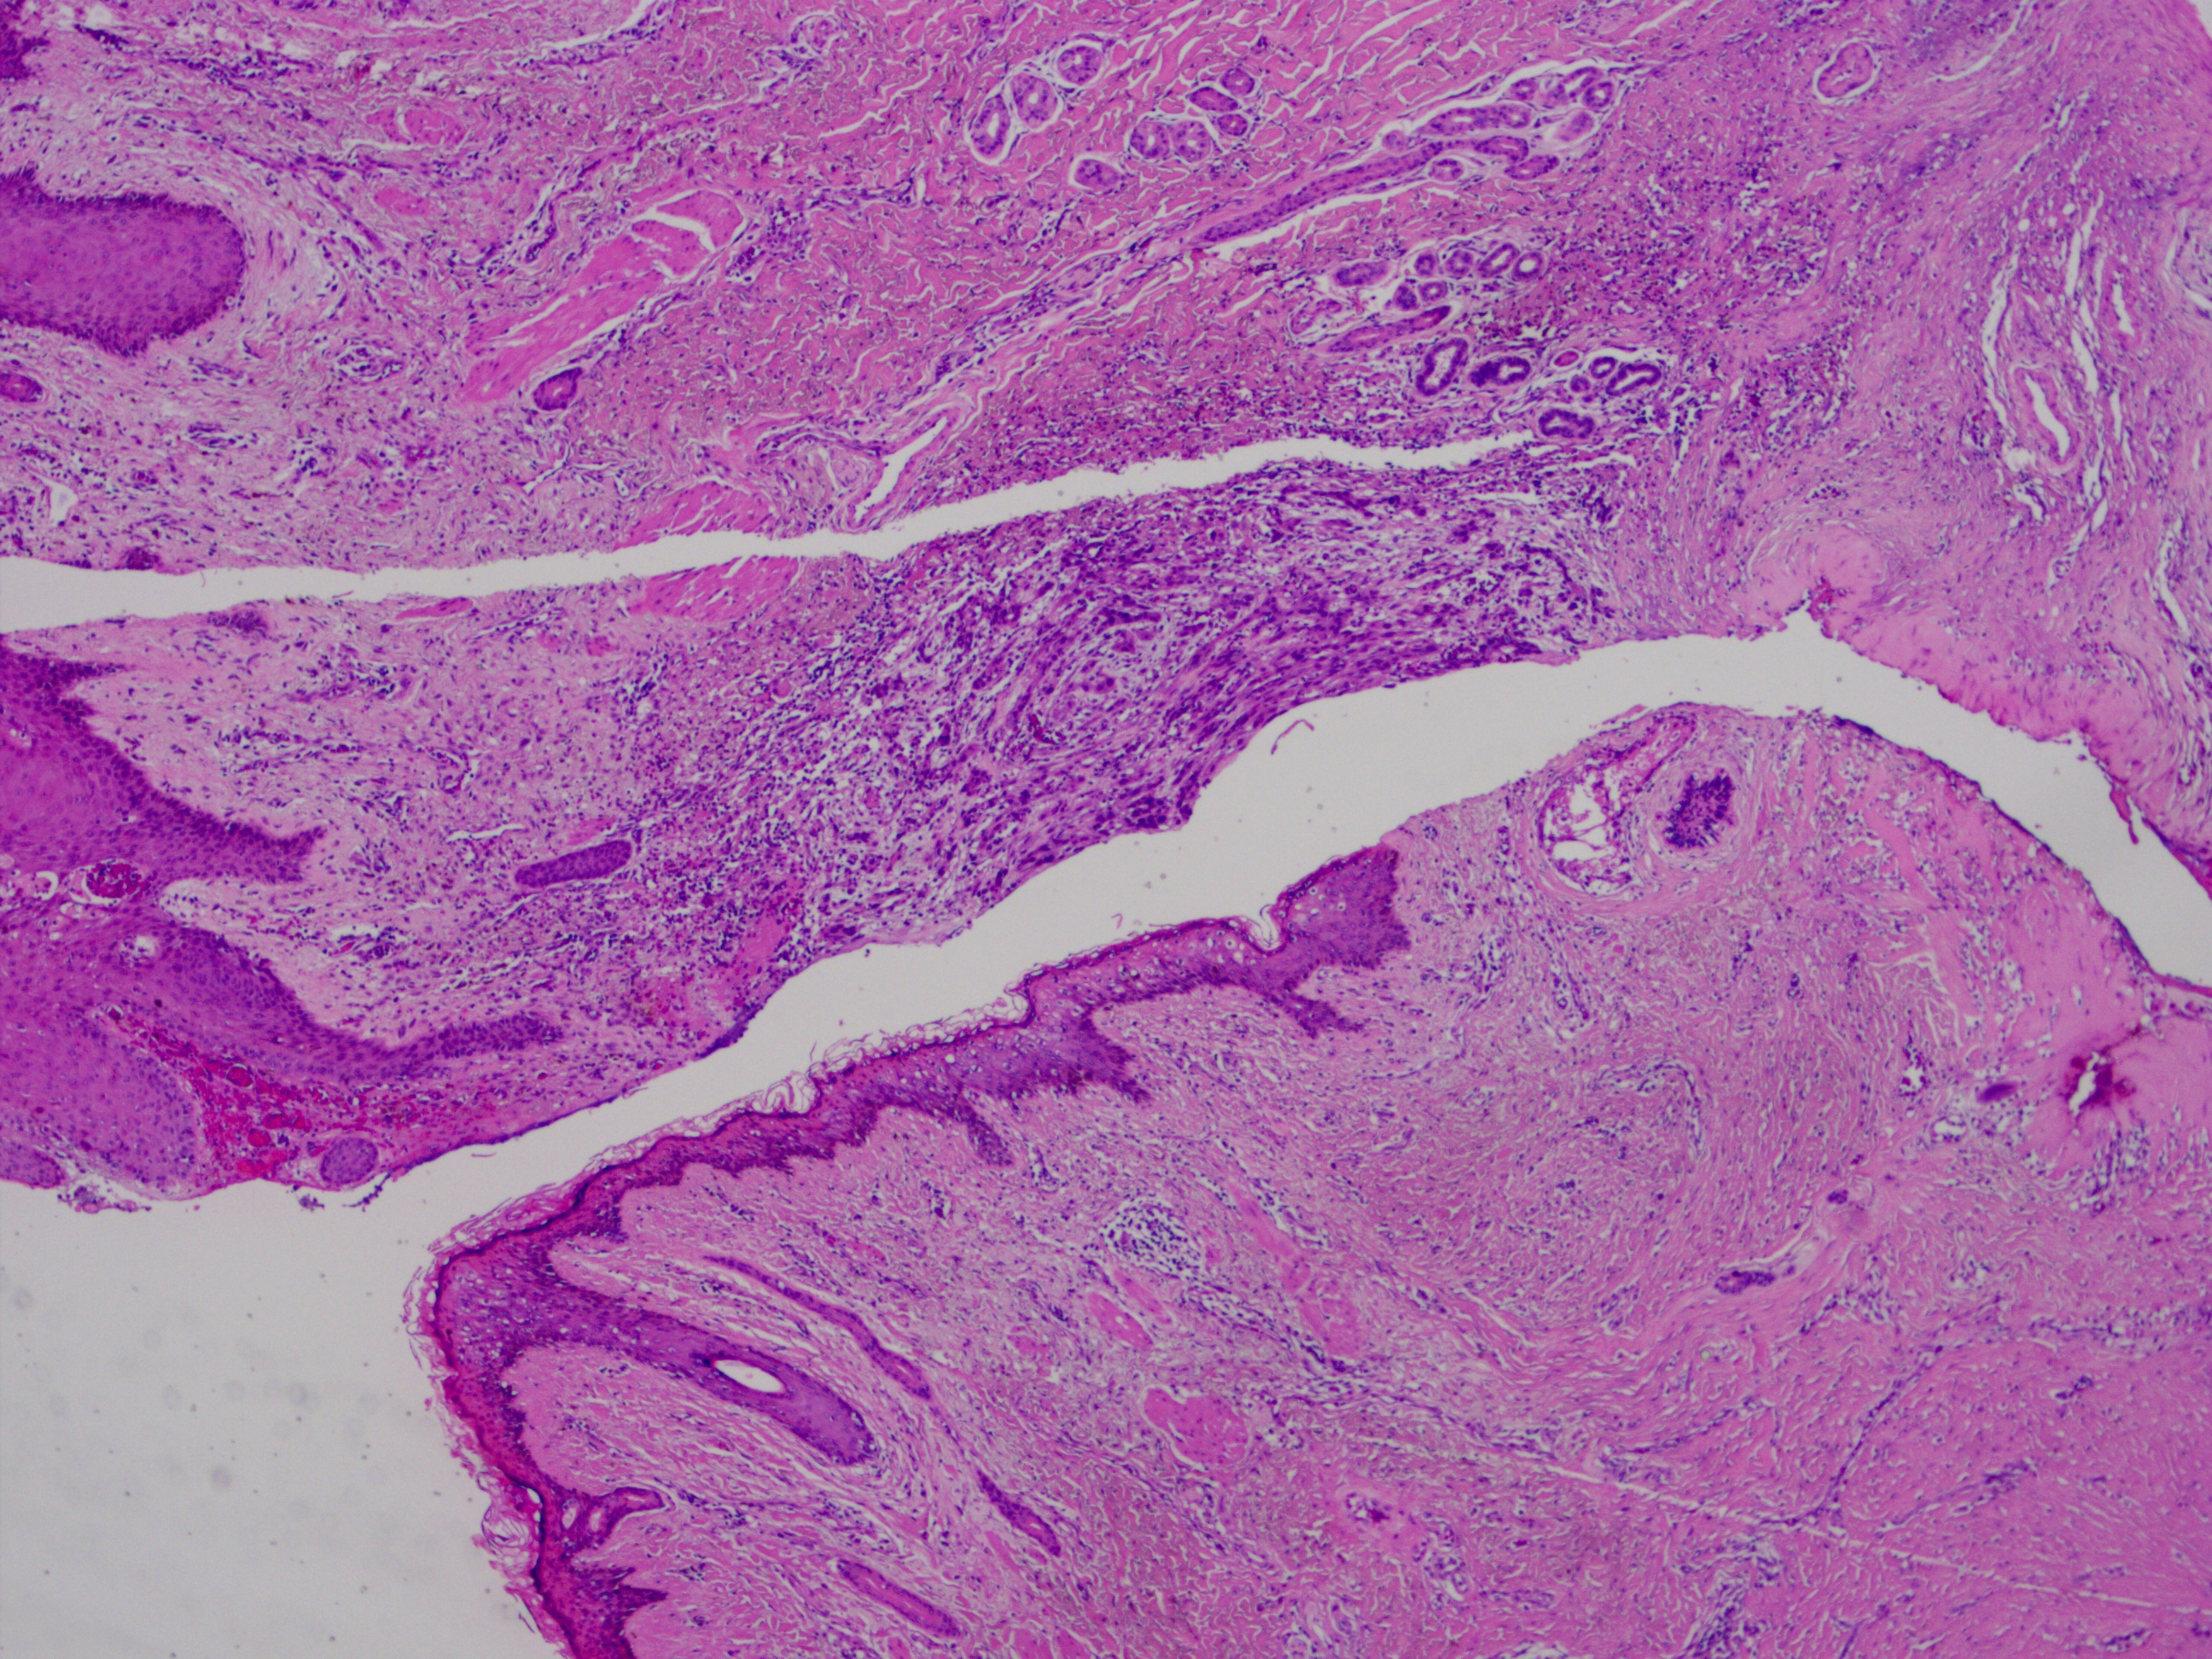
Above: ×40.
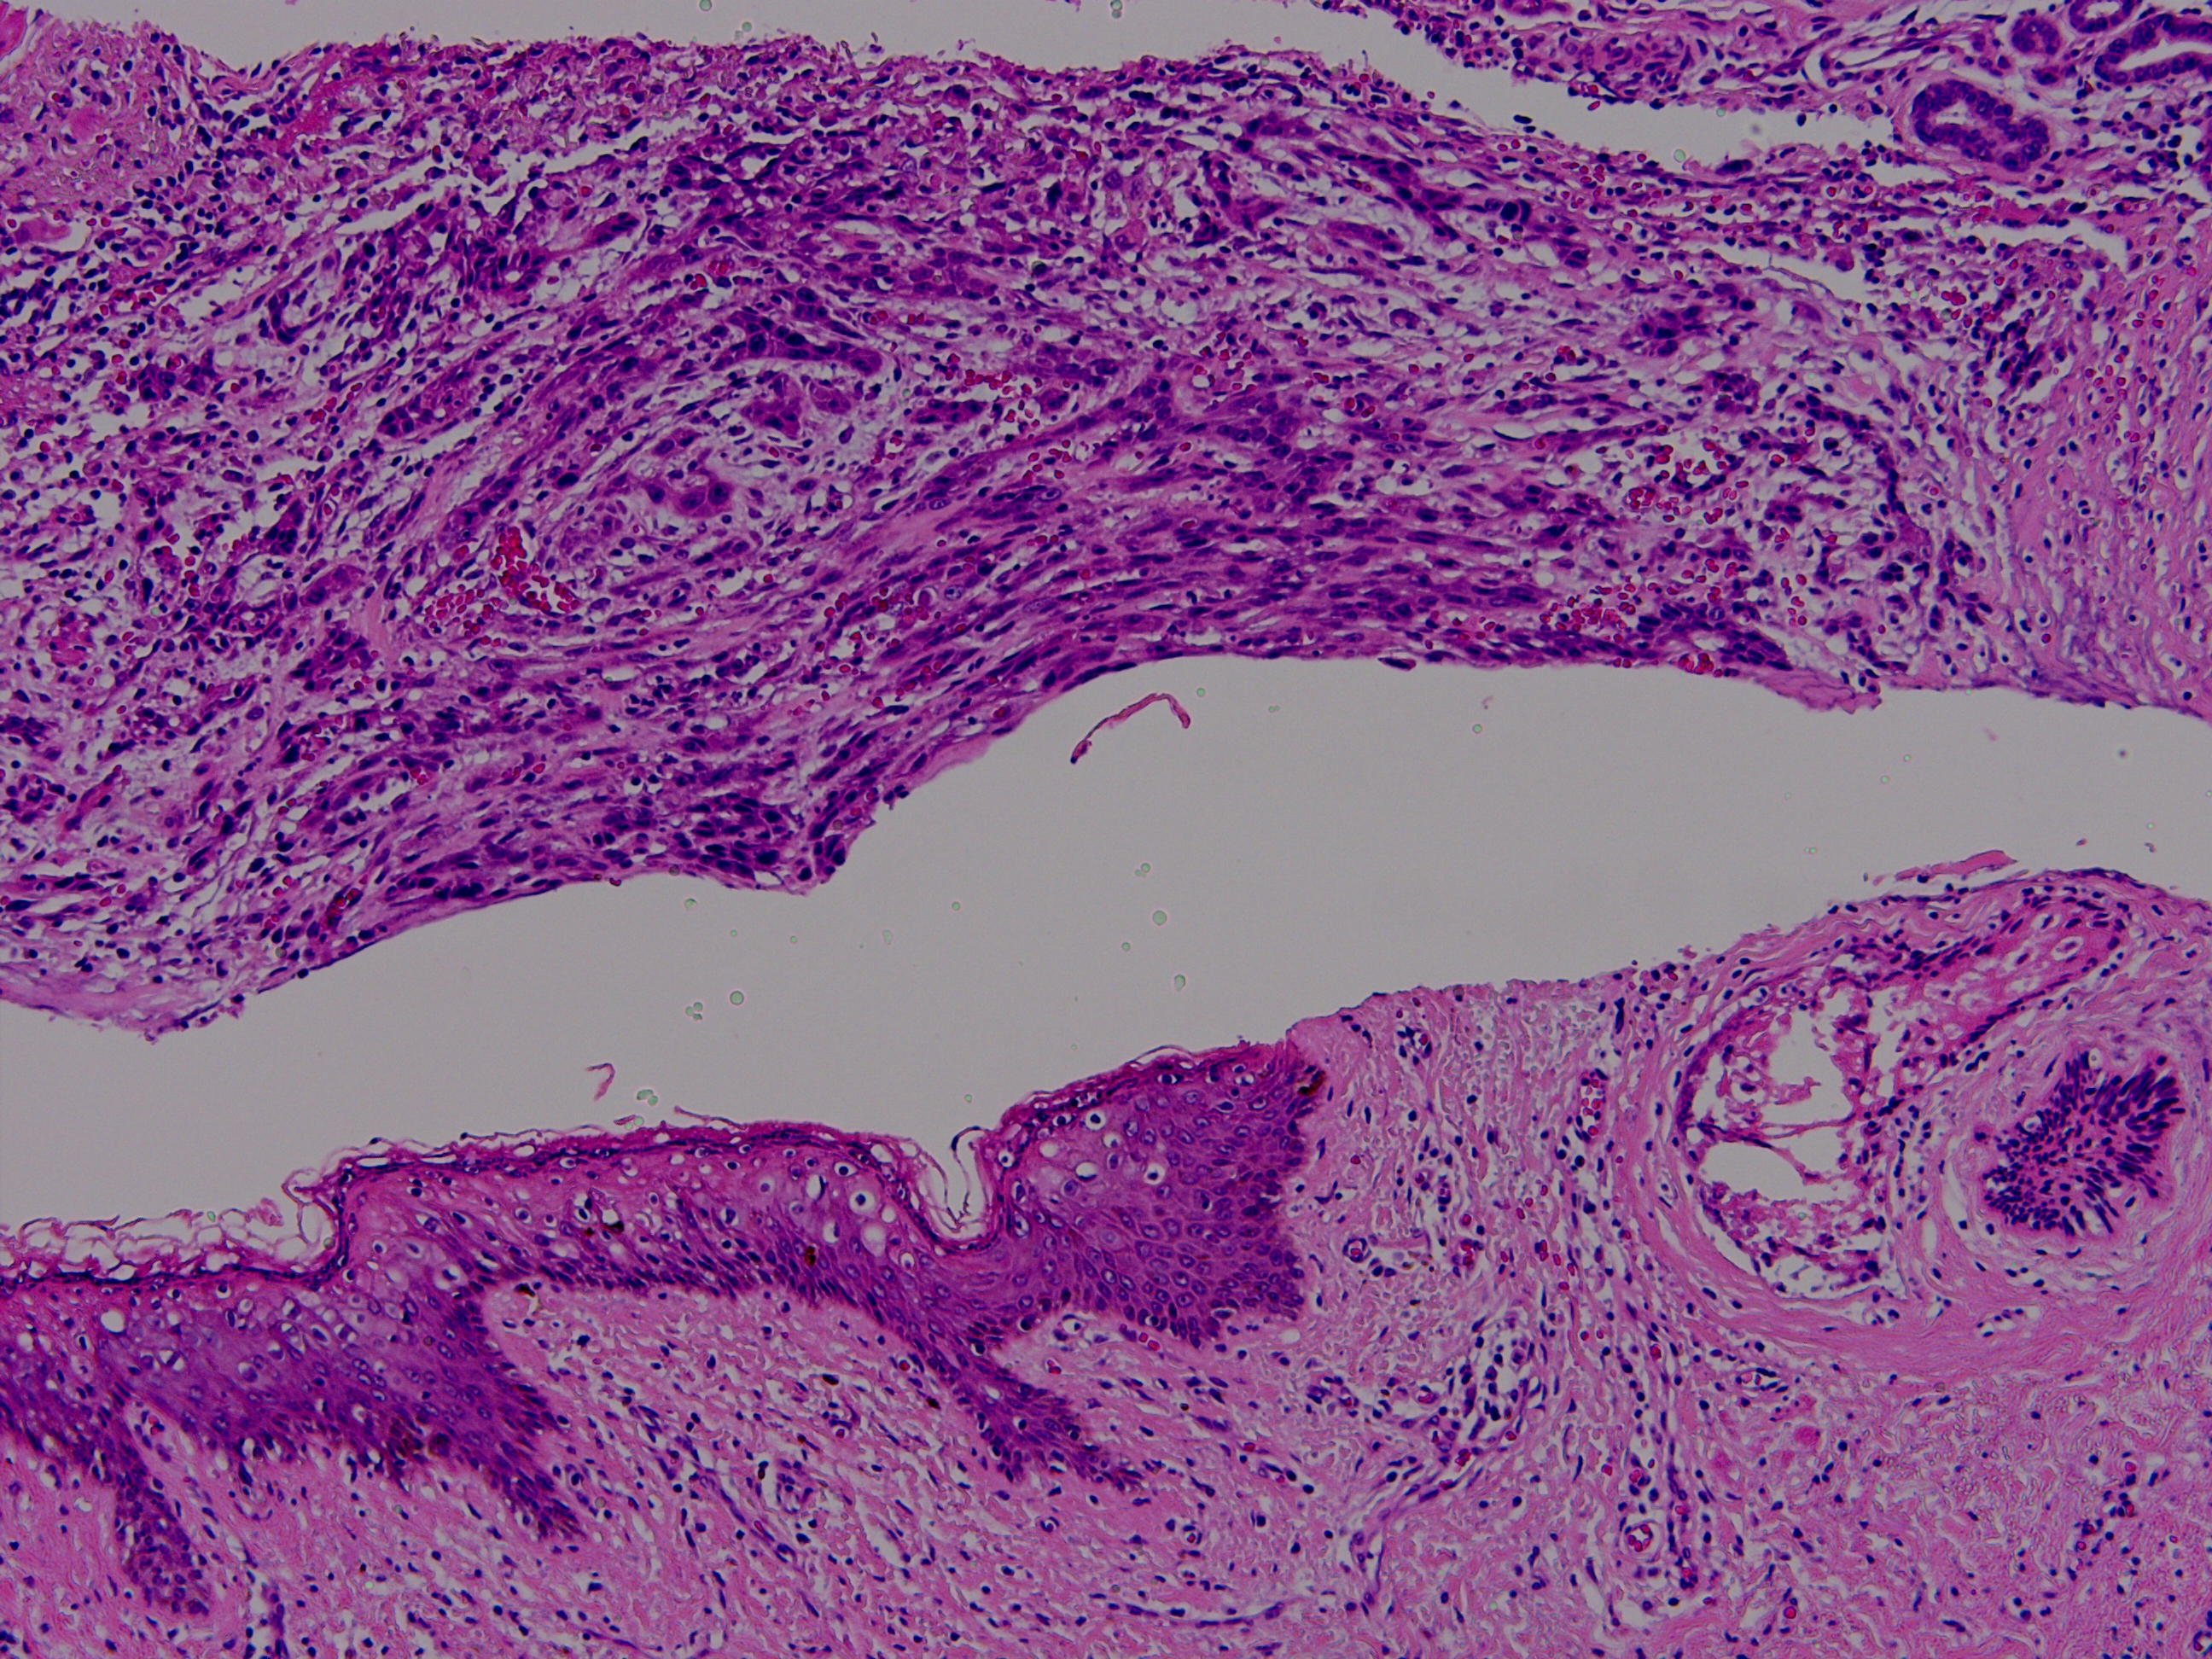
Above: ×100.
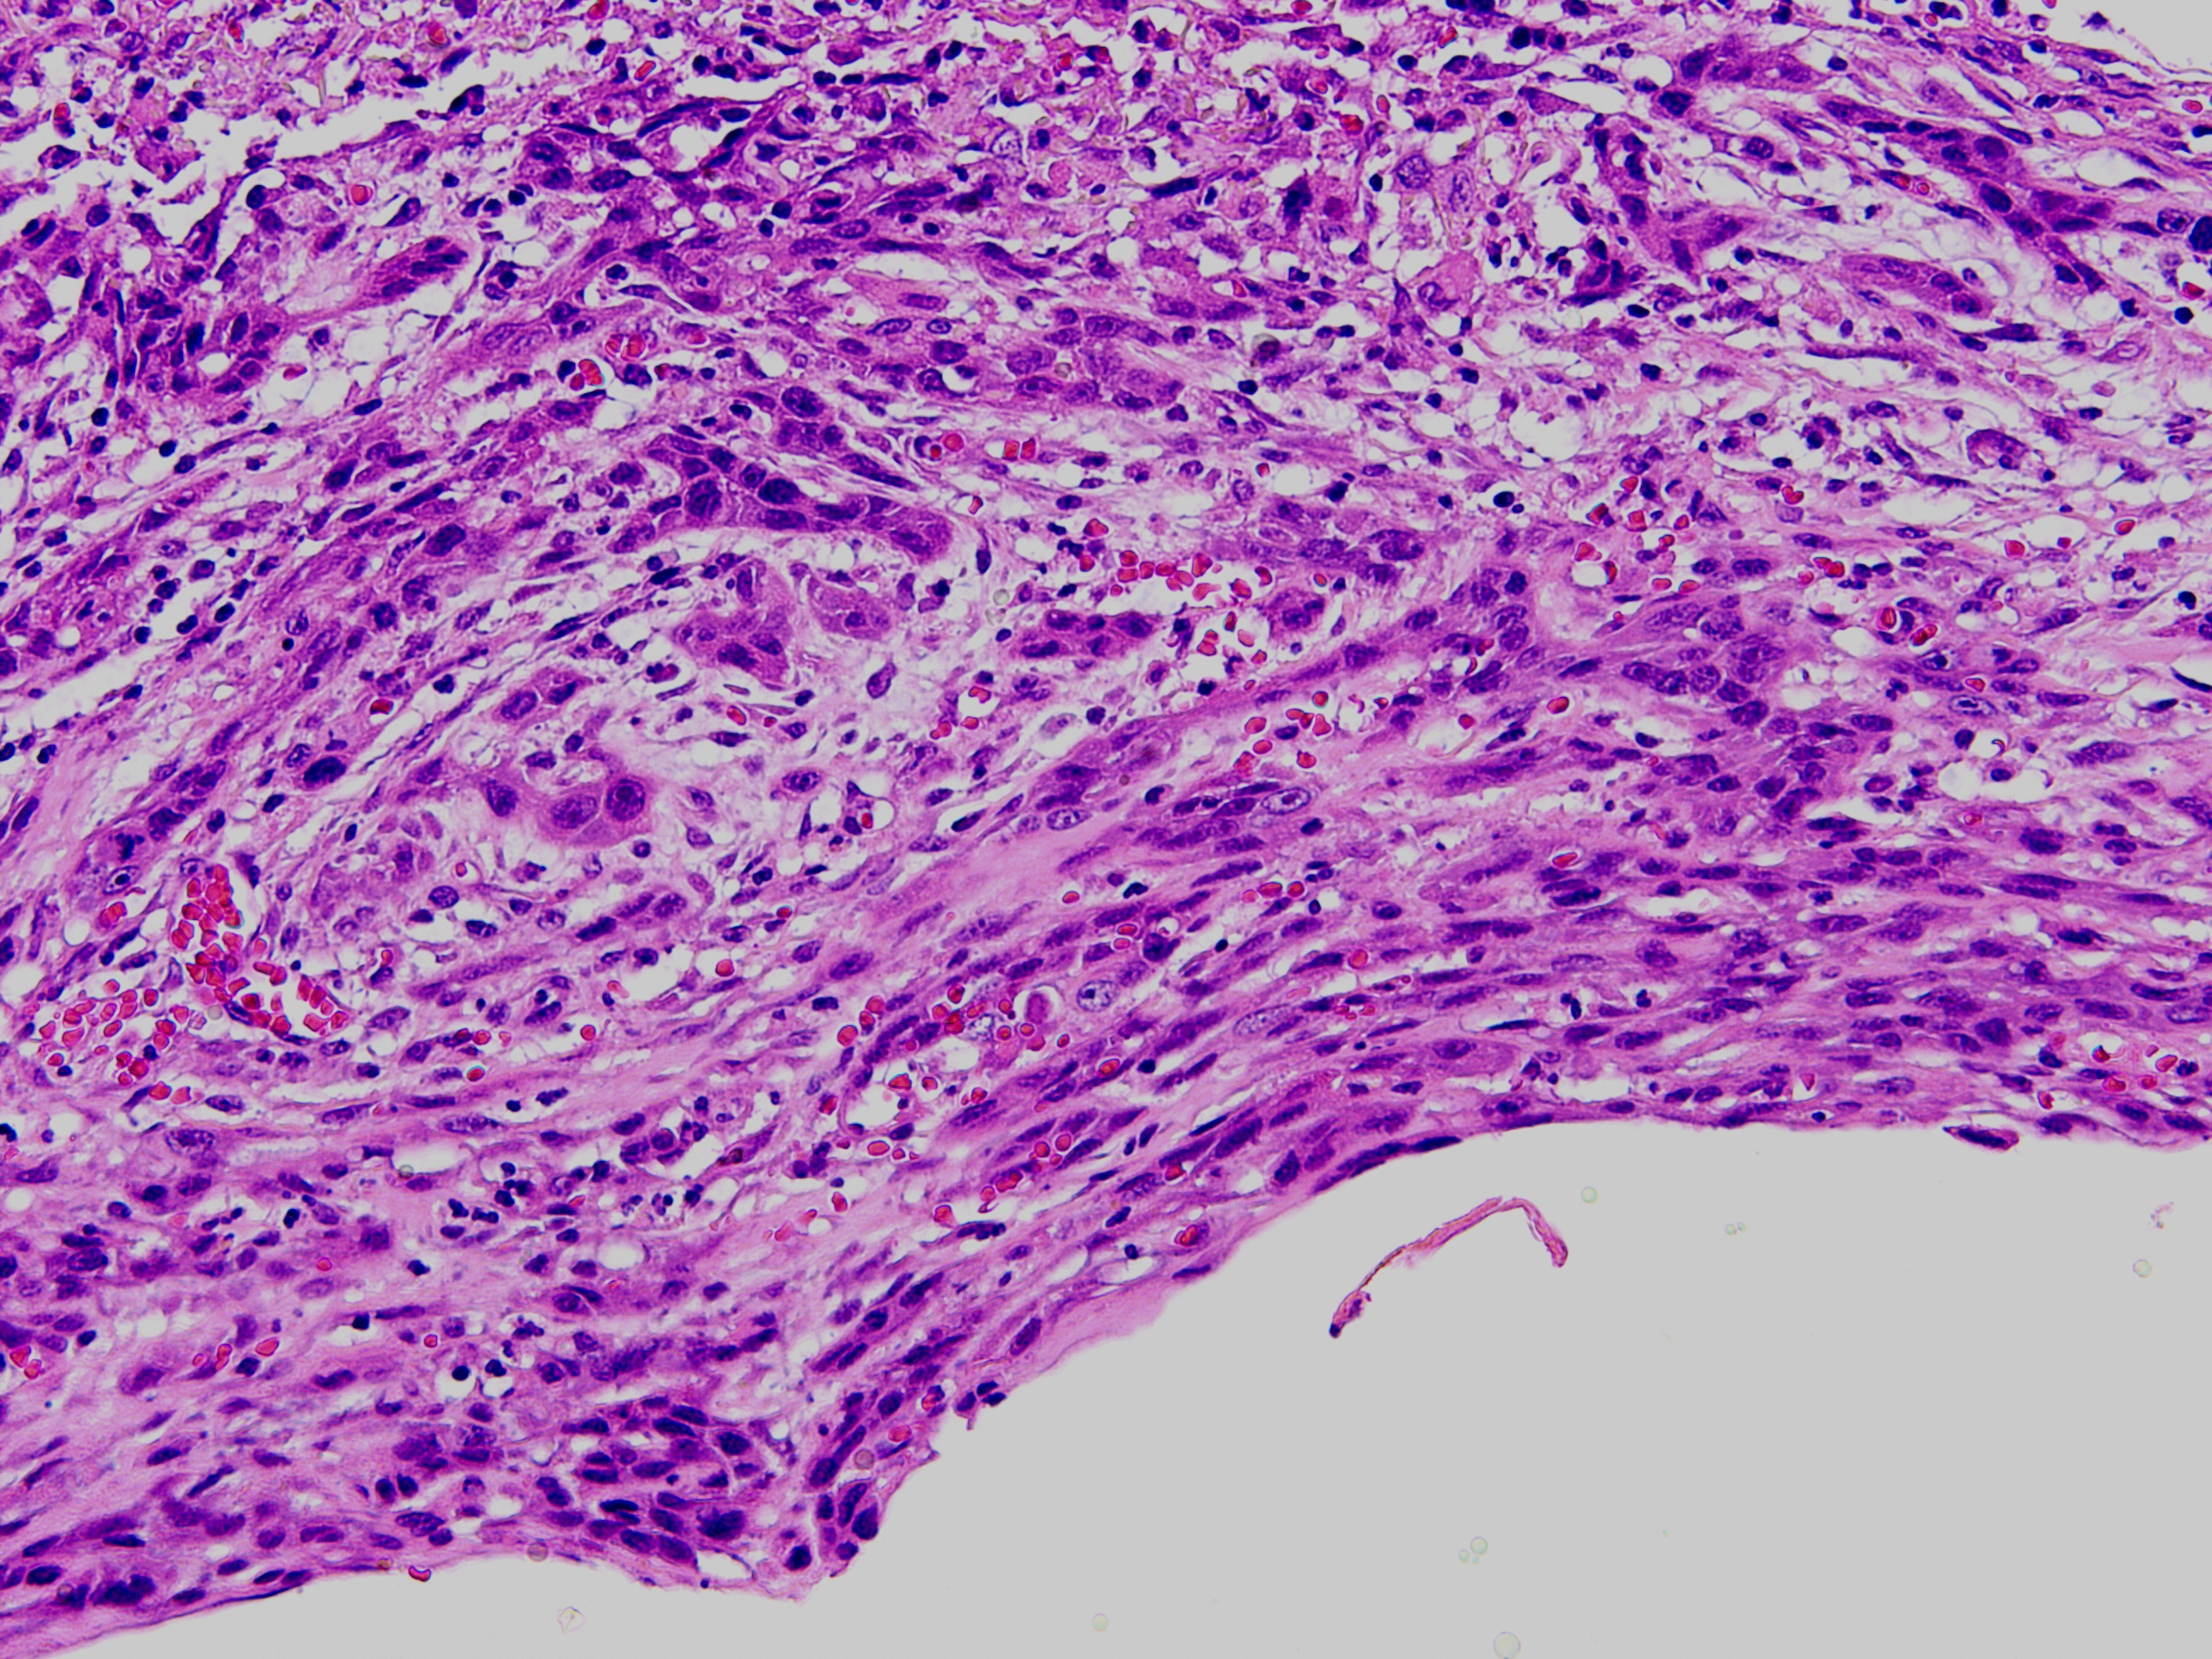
Above: ×200.
H&E-stained tissue from a patient who had surgery for a lesion of the tongue. The photos show the lesion.
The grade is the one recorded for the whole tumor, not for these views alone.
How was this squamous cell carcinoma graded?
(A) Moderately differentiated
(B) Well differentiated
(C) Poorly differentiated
Poorly differentiated (option C).